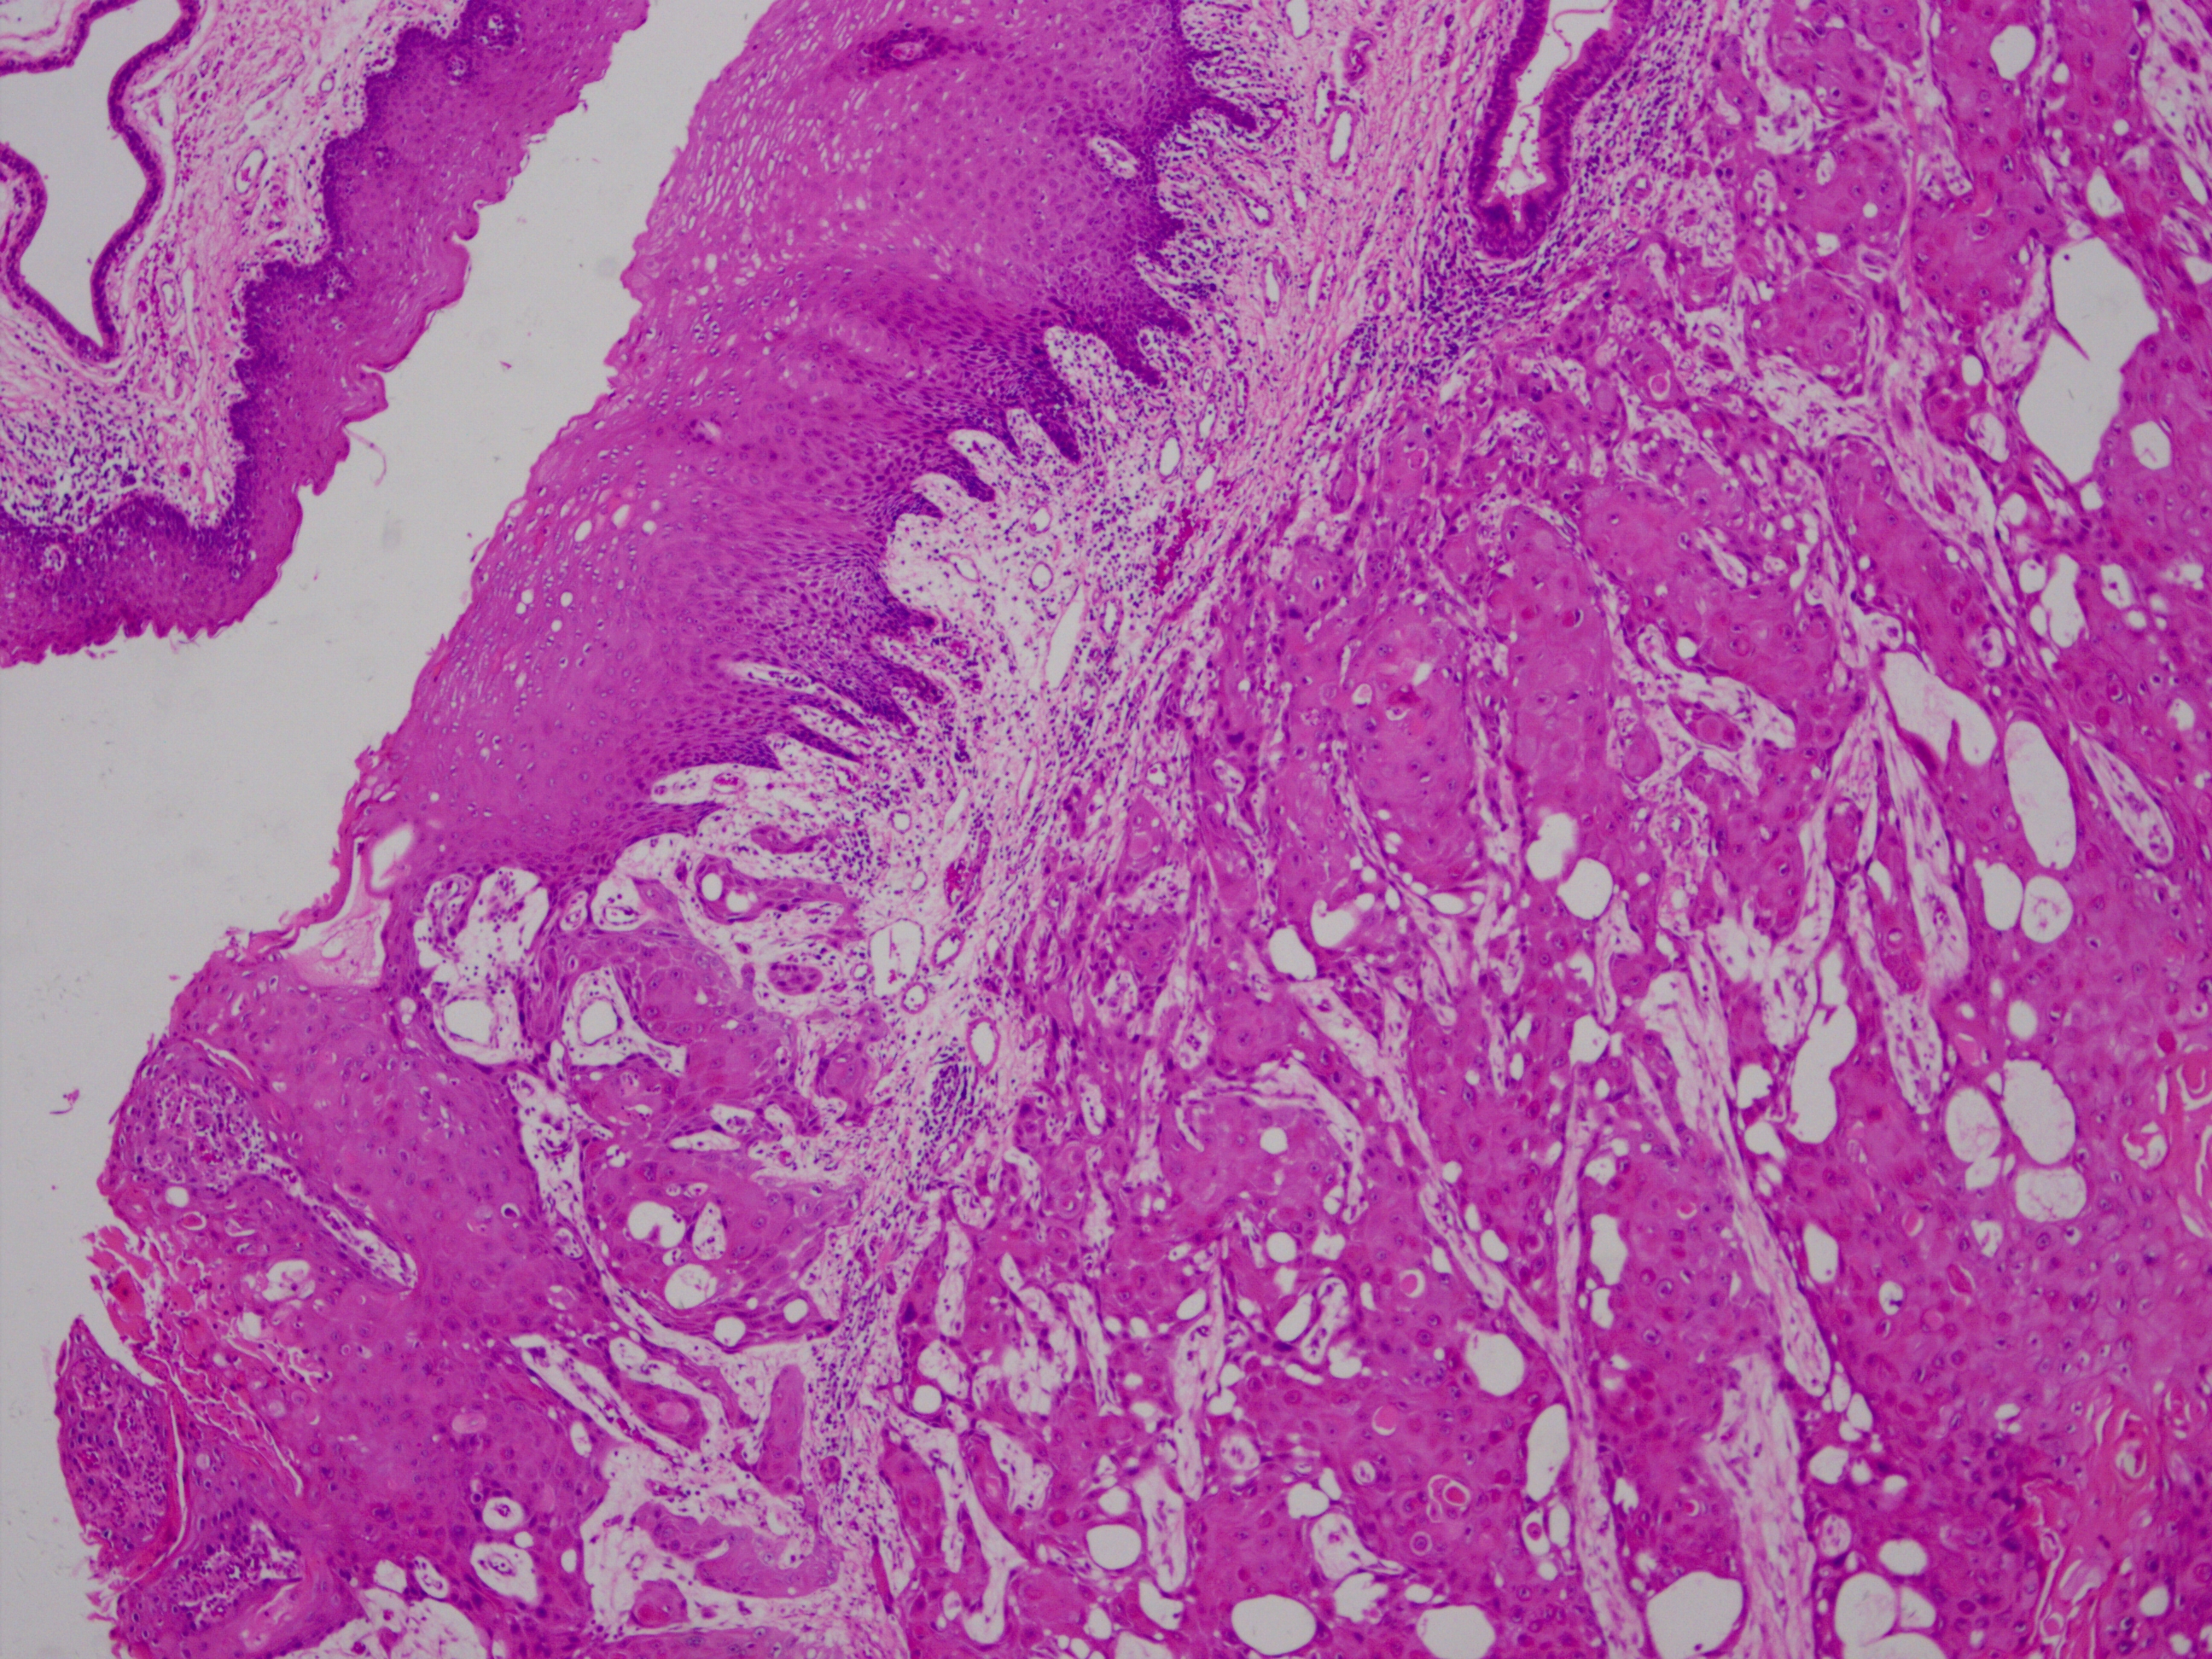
Image 1: H&E stain, 4x objective.
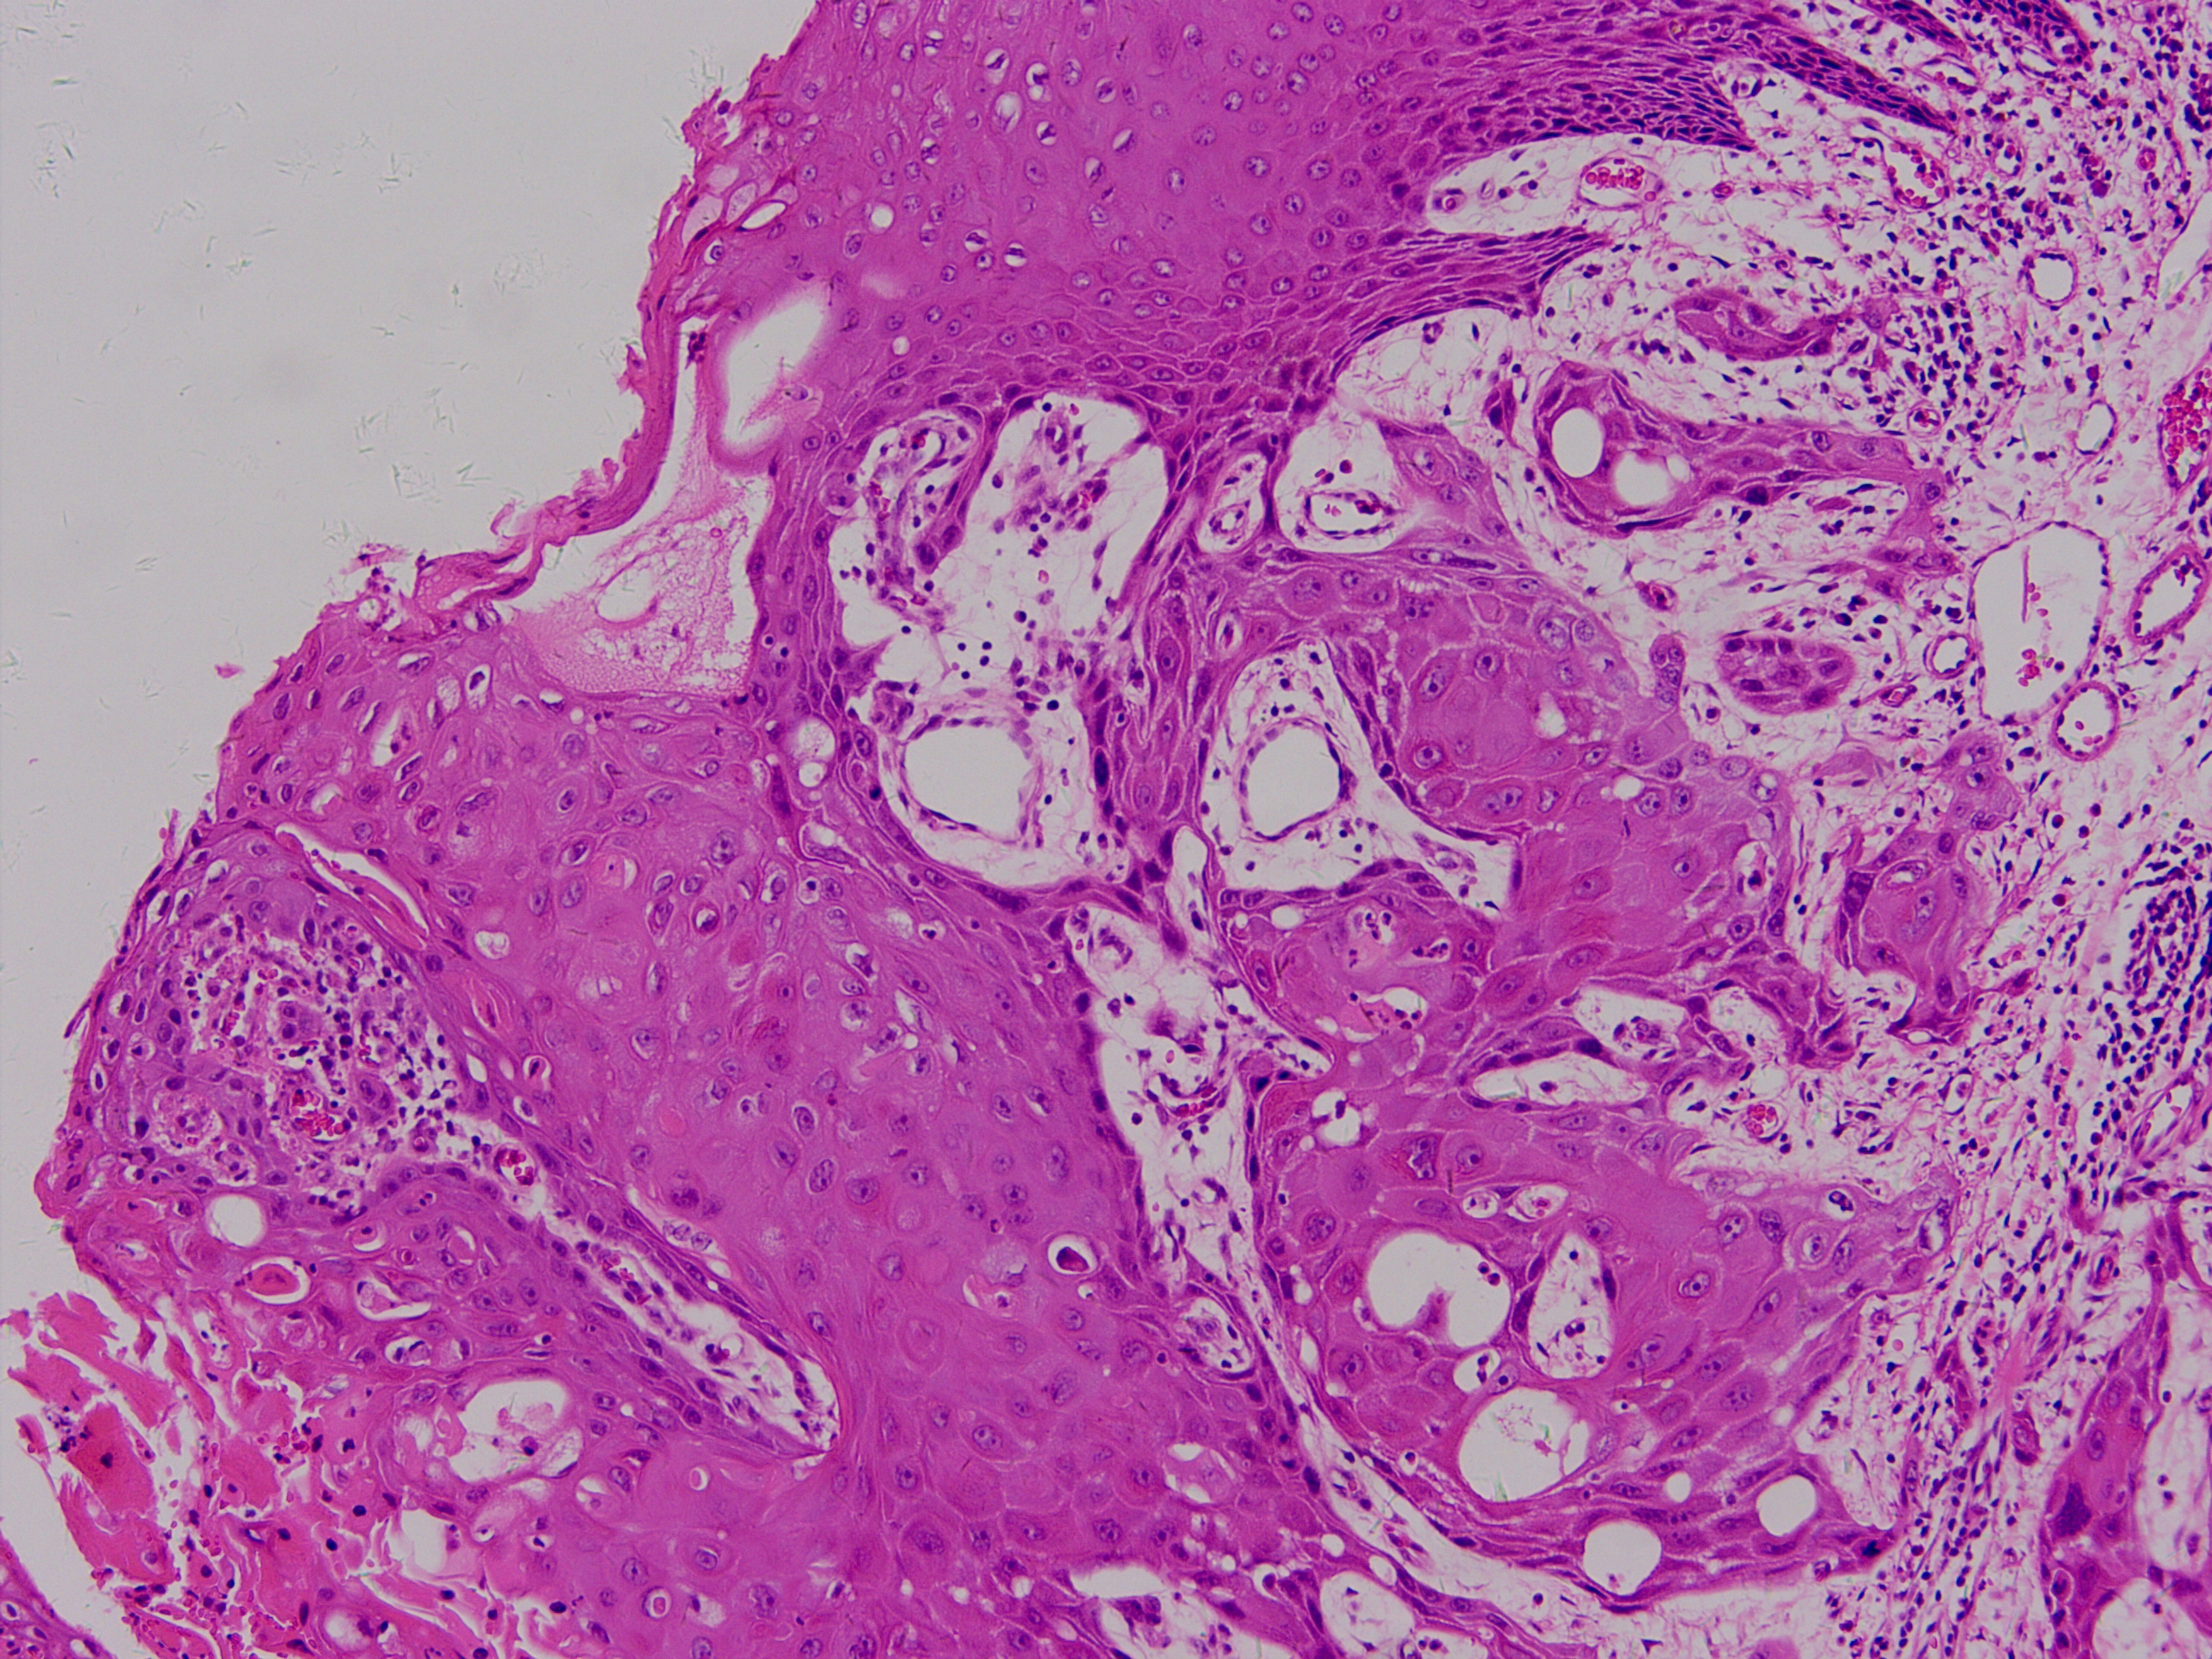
Image 2: H&E stain, 10x objective.
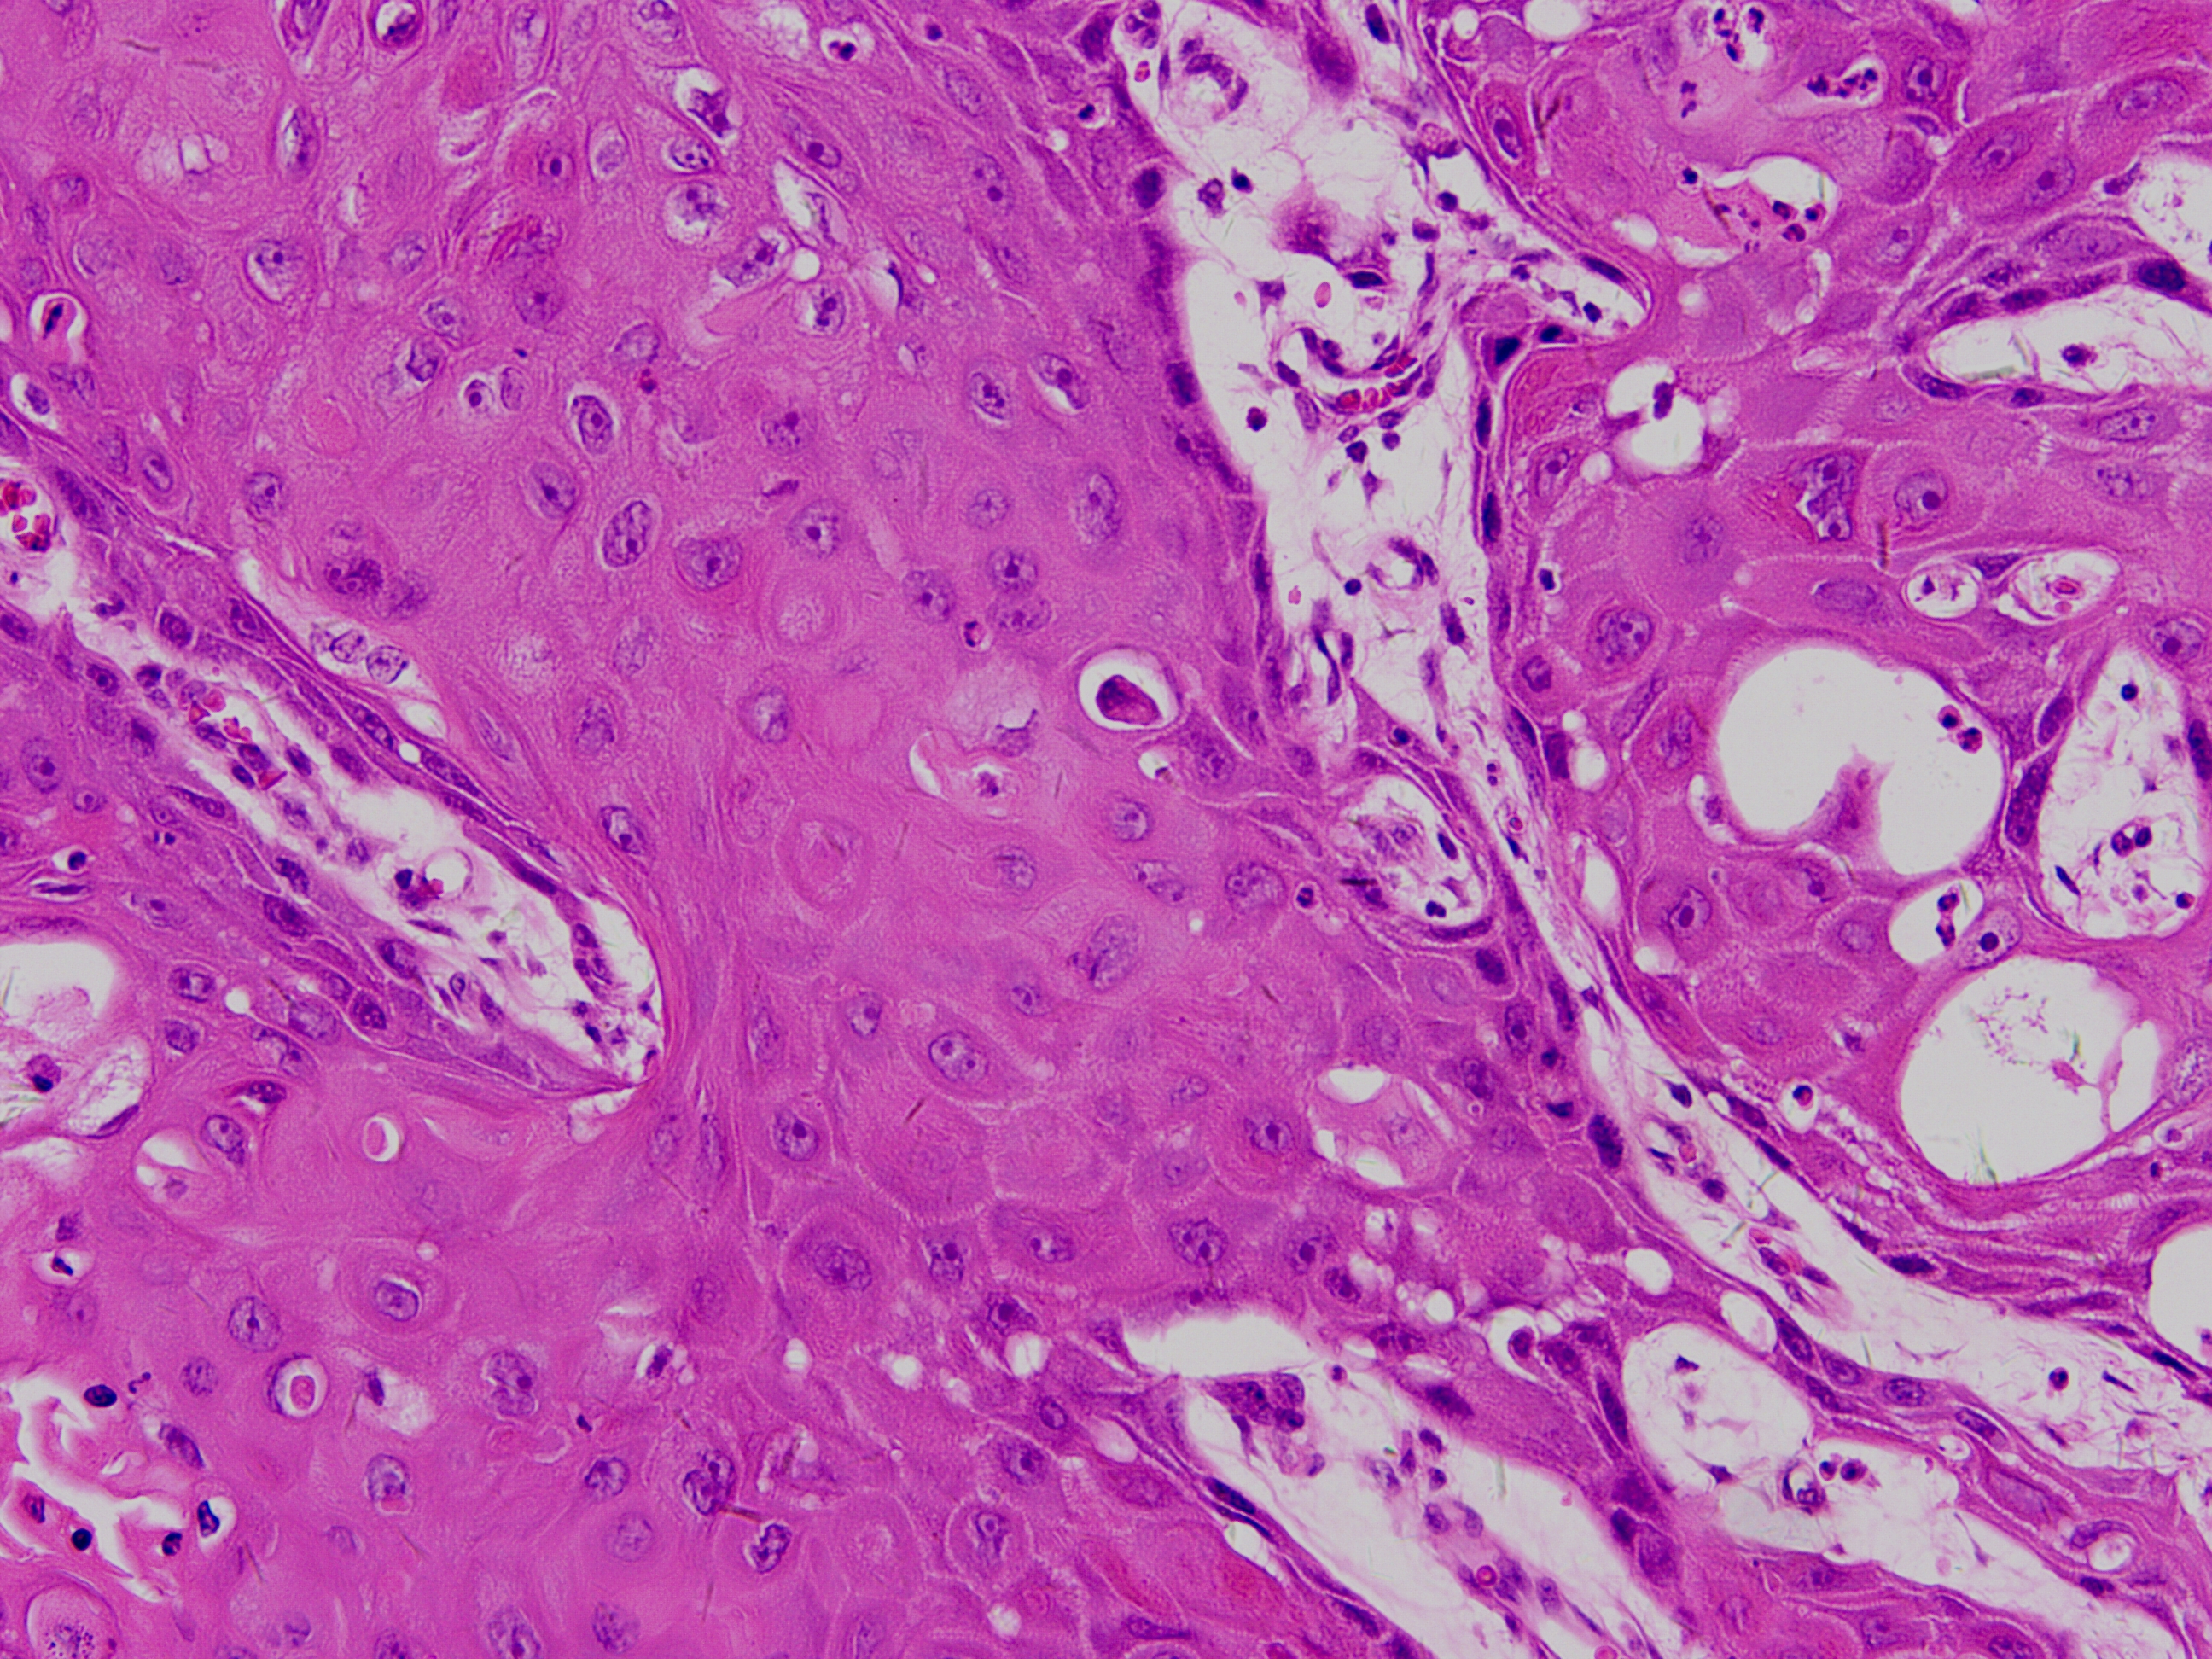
Image 3: H&E stain, 20x objective.
Formalin-fixed, paraffin-embedded tissue from the tongue, stained with H&E; three microscope photos from the tumor.
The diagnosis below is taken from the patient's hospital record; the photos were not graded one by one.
{"diagnosis": "oral squamous cell carcinoma", "differentiation": "well differentiated"}